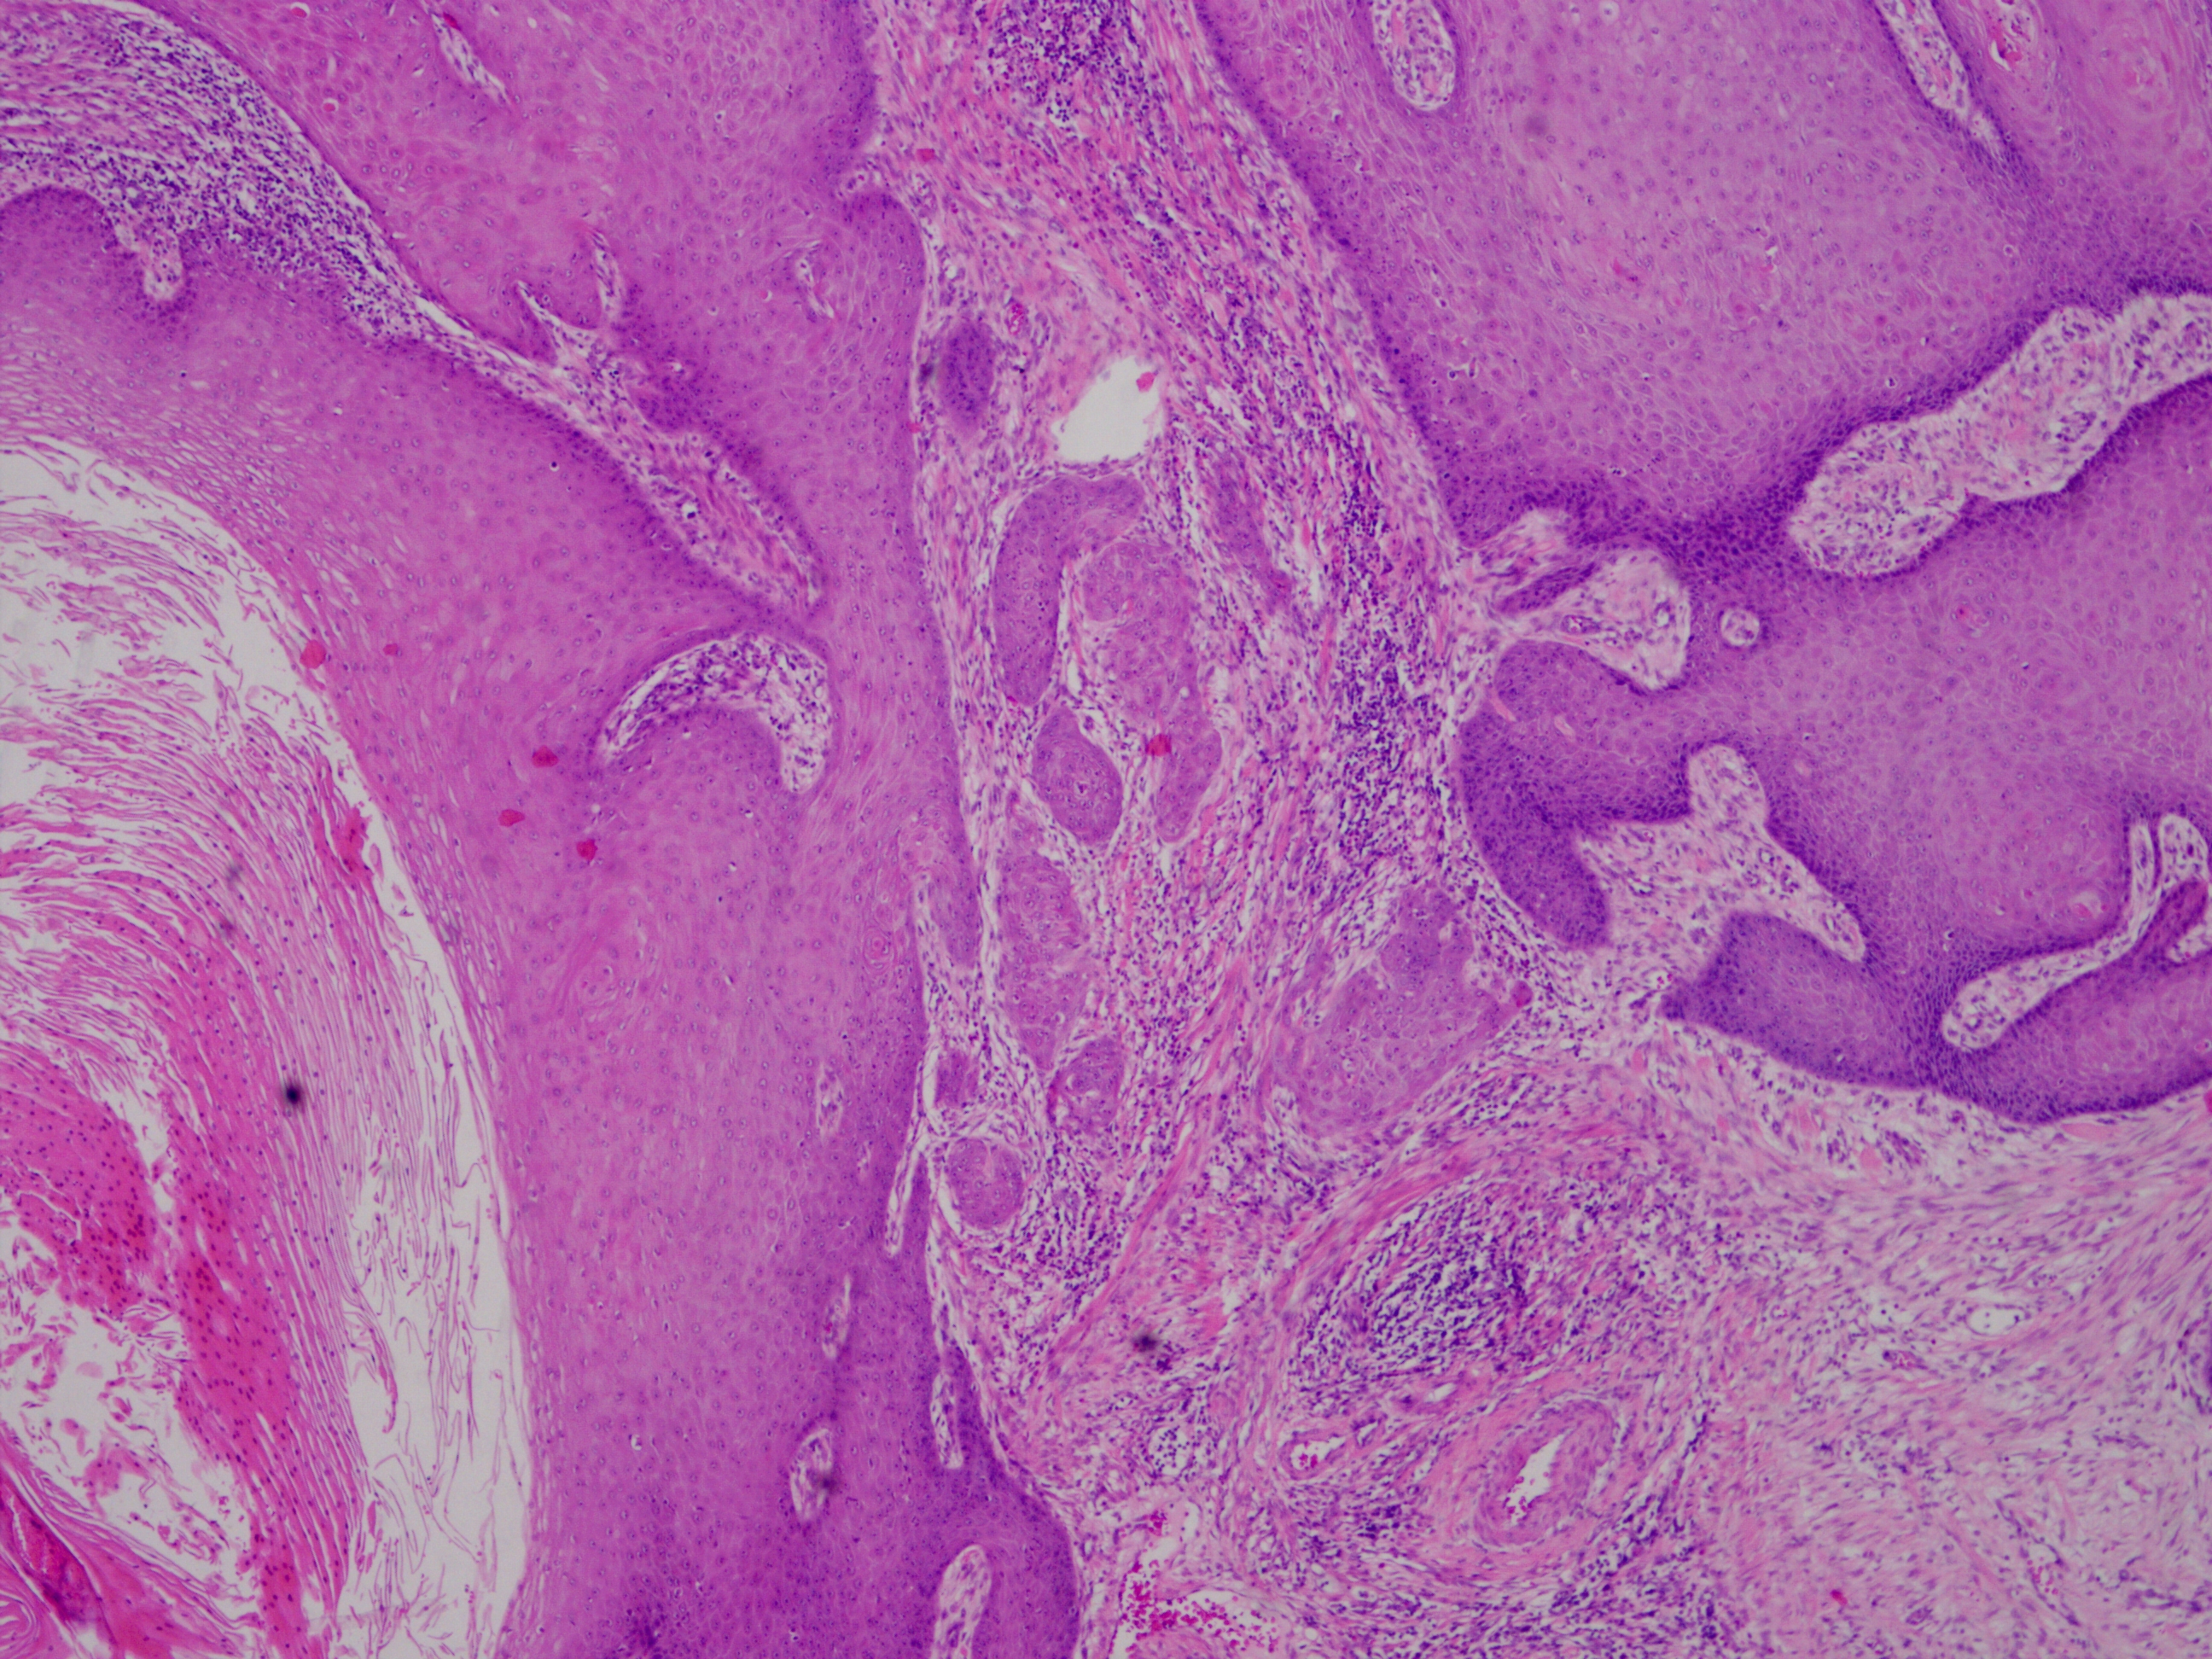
View 1: ×40.
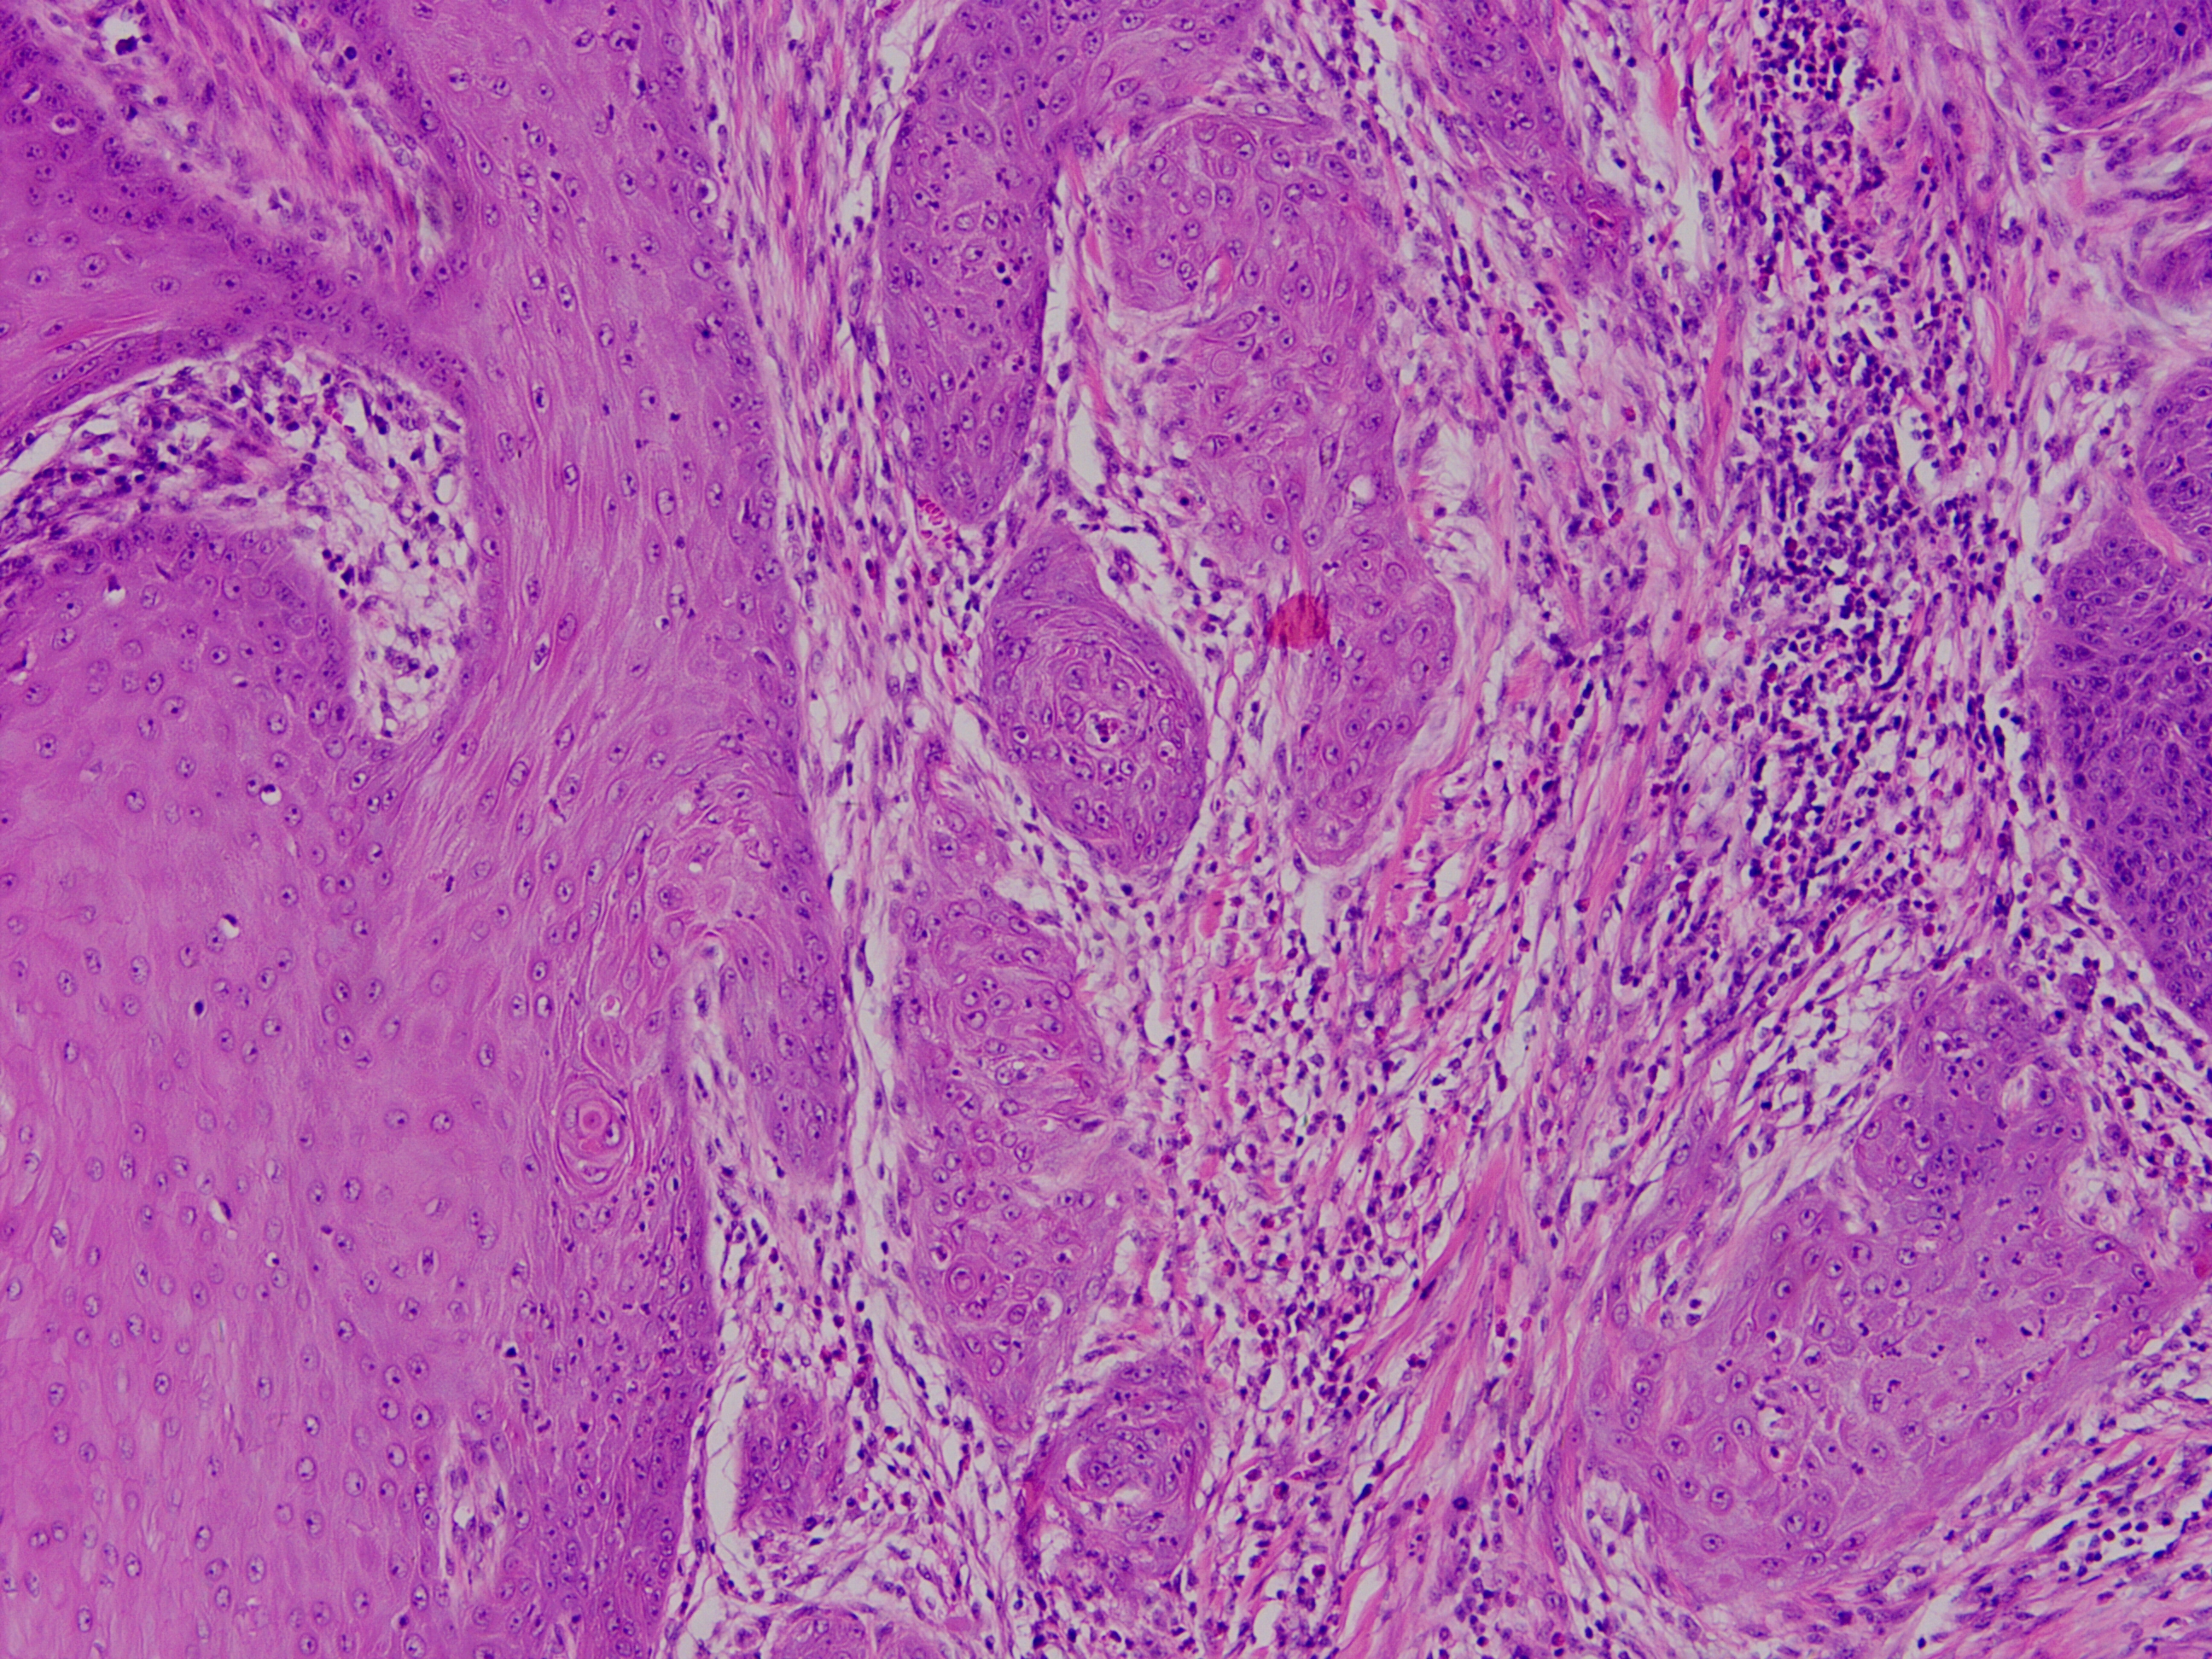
View 2: ×100.
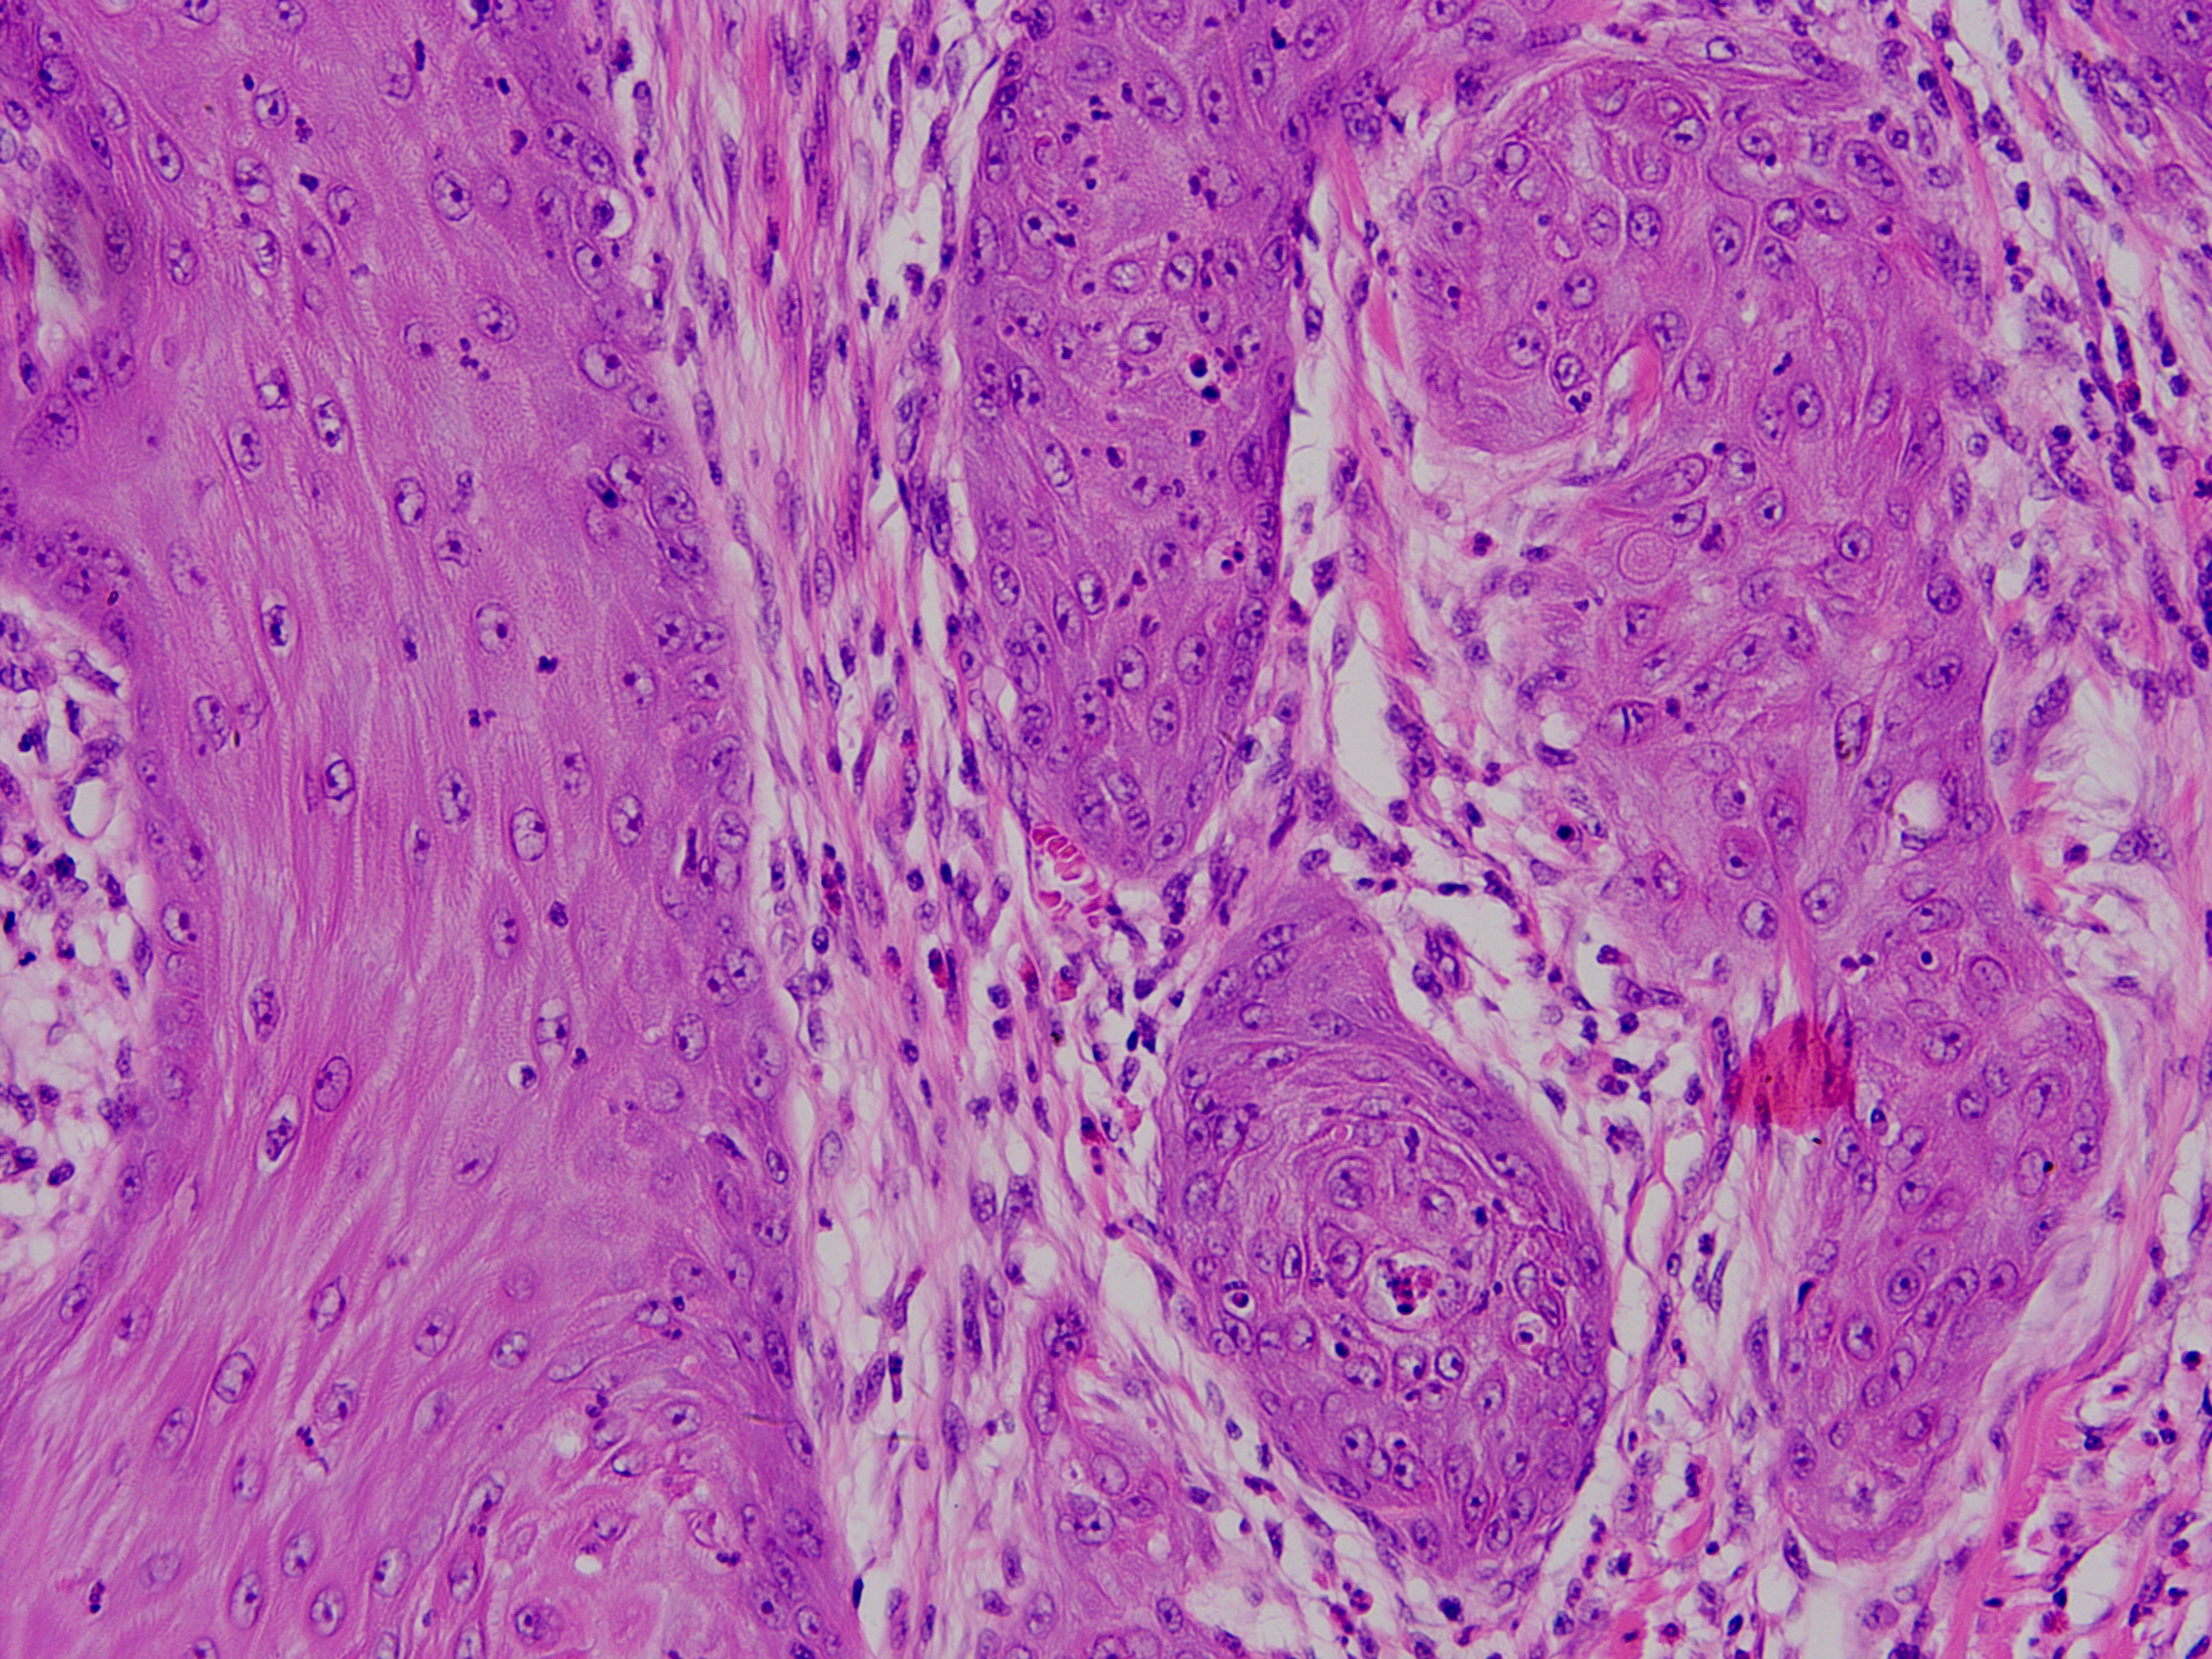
View 3: ×200.
Hematoxylin and eosin section from the gingiva or jaw, with the tumor core photographed through the microscope.
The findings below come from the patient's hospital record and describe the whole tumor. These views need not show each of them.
Diagnosis: oral squamous cell carcinoma
Histologic grade: well differentiated
Perineural invasion: not noted
Intravascular tumor emboli: not noted
Lymph node metastasis: not noted
Resection margin: clear of tumor